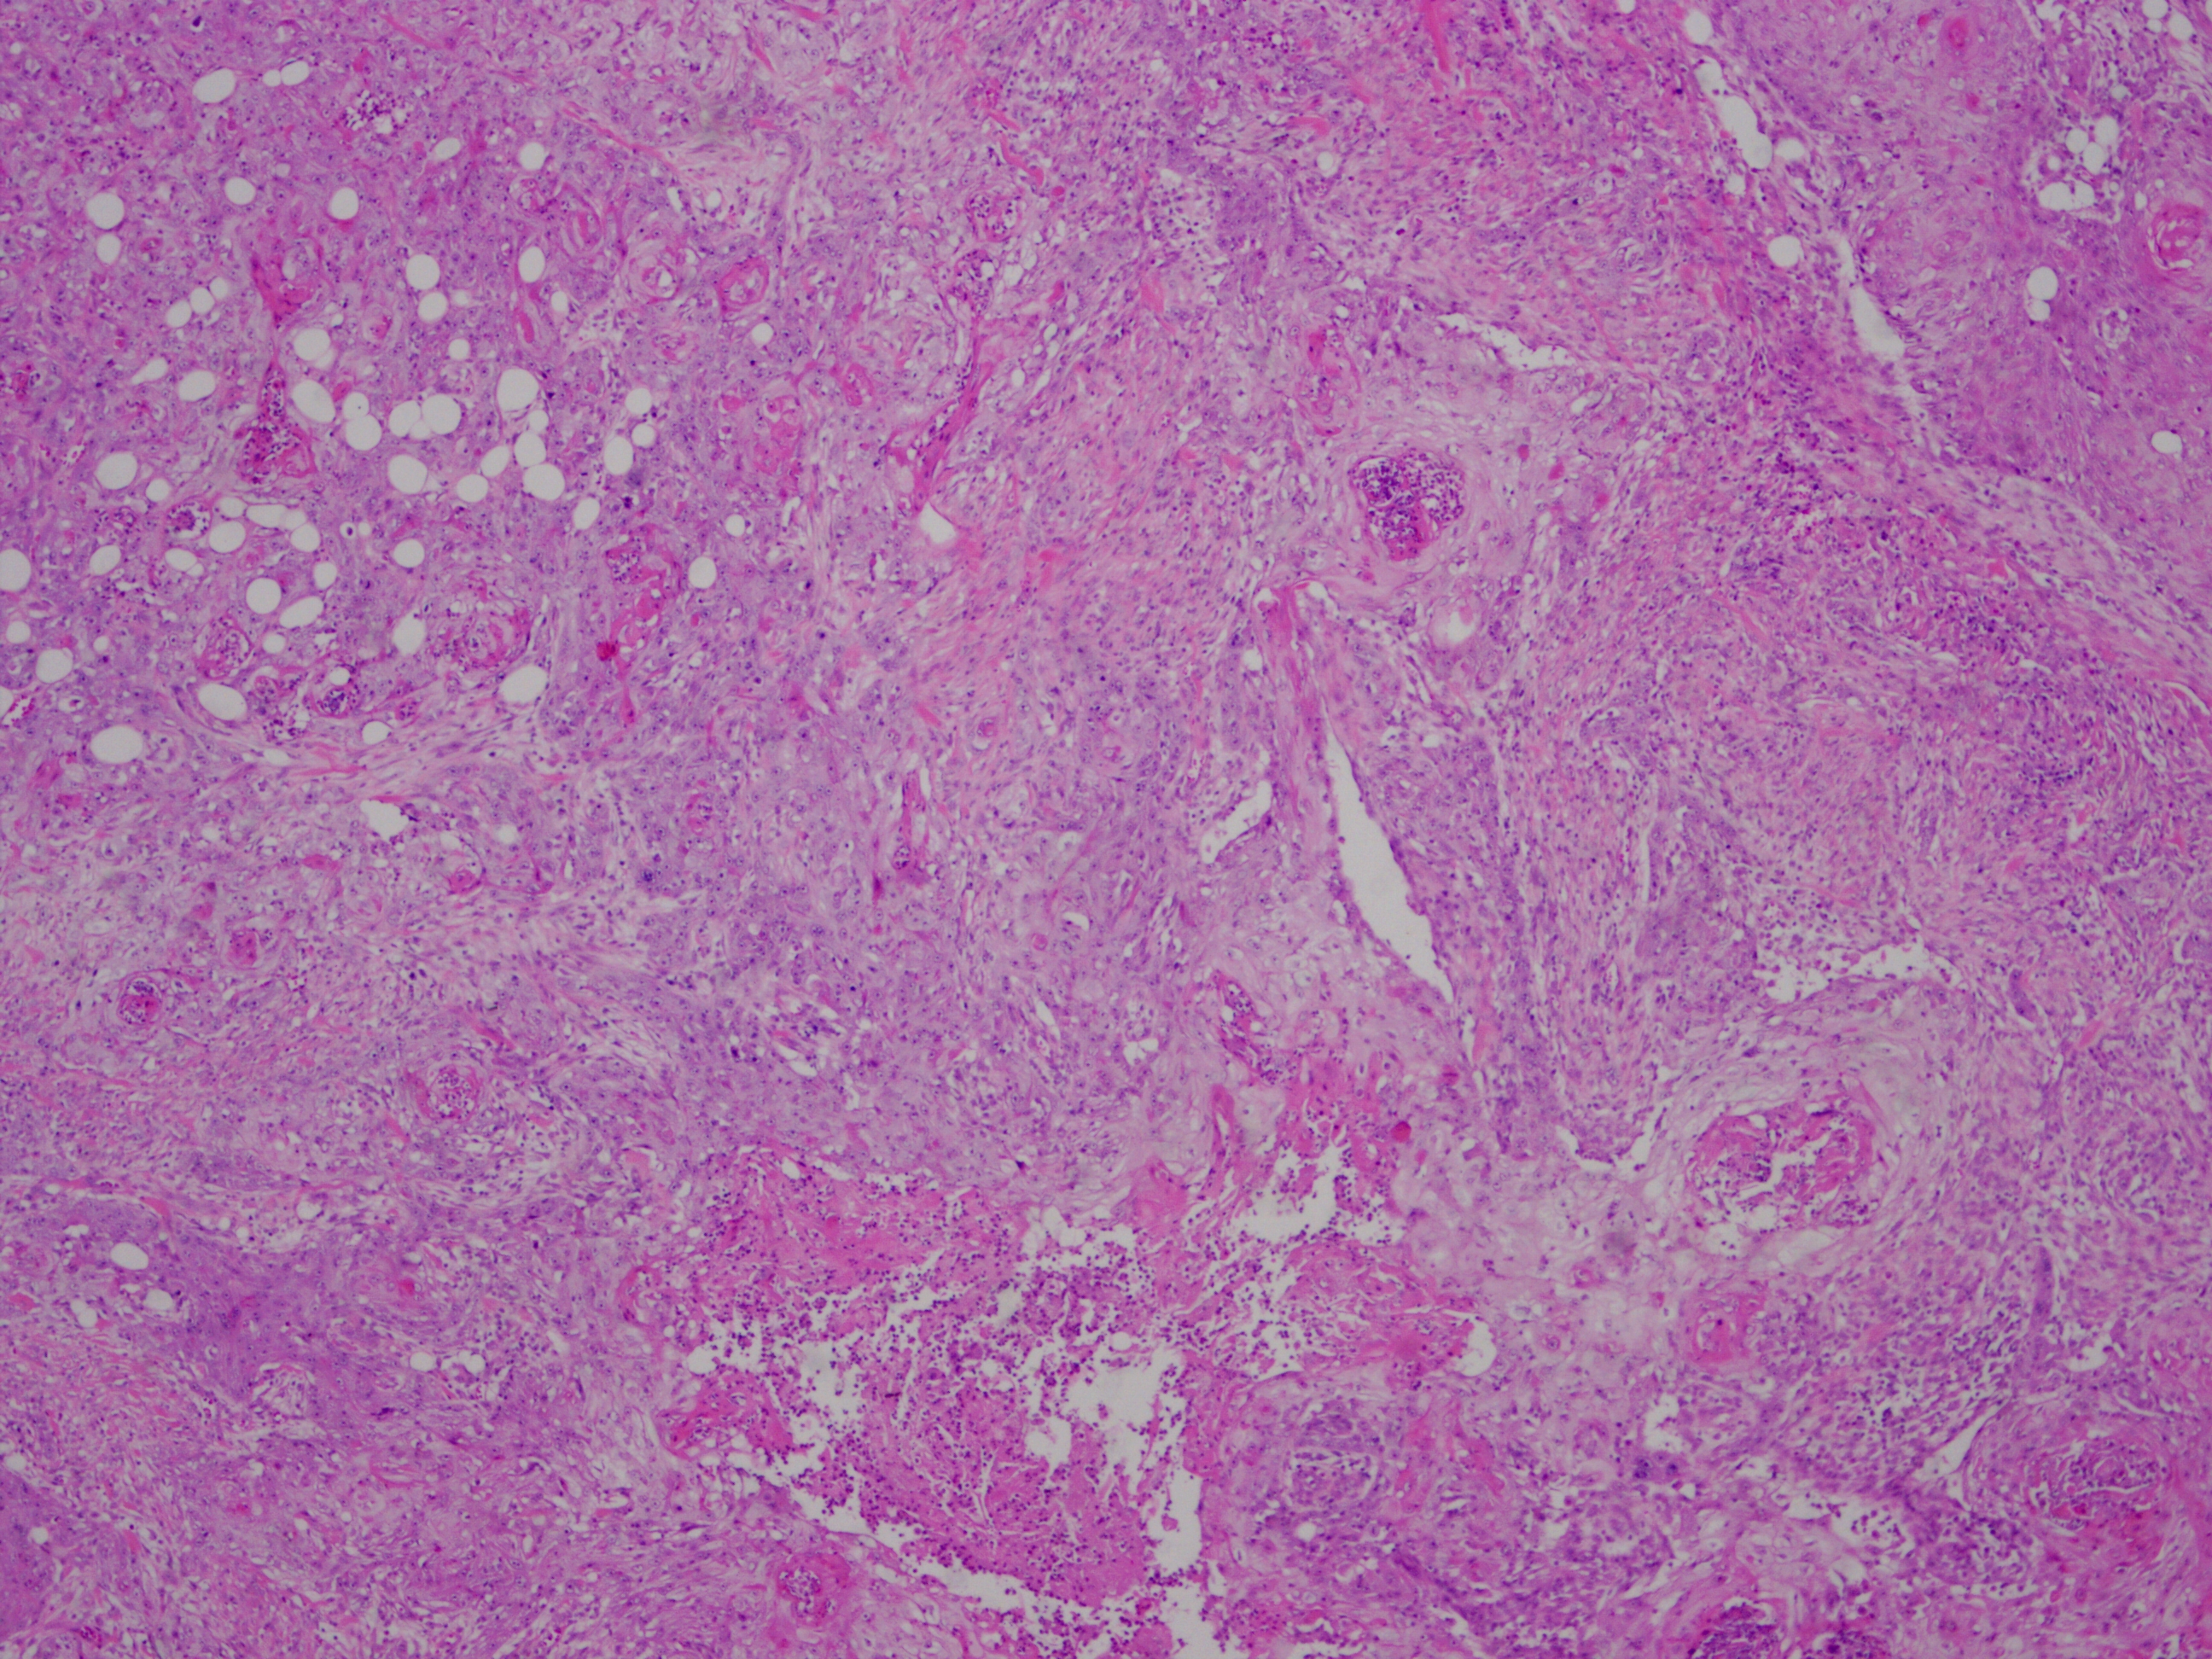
View 1: original magnification x40.
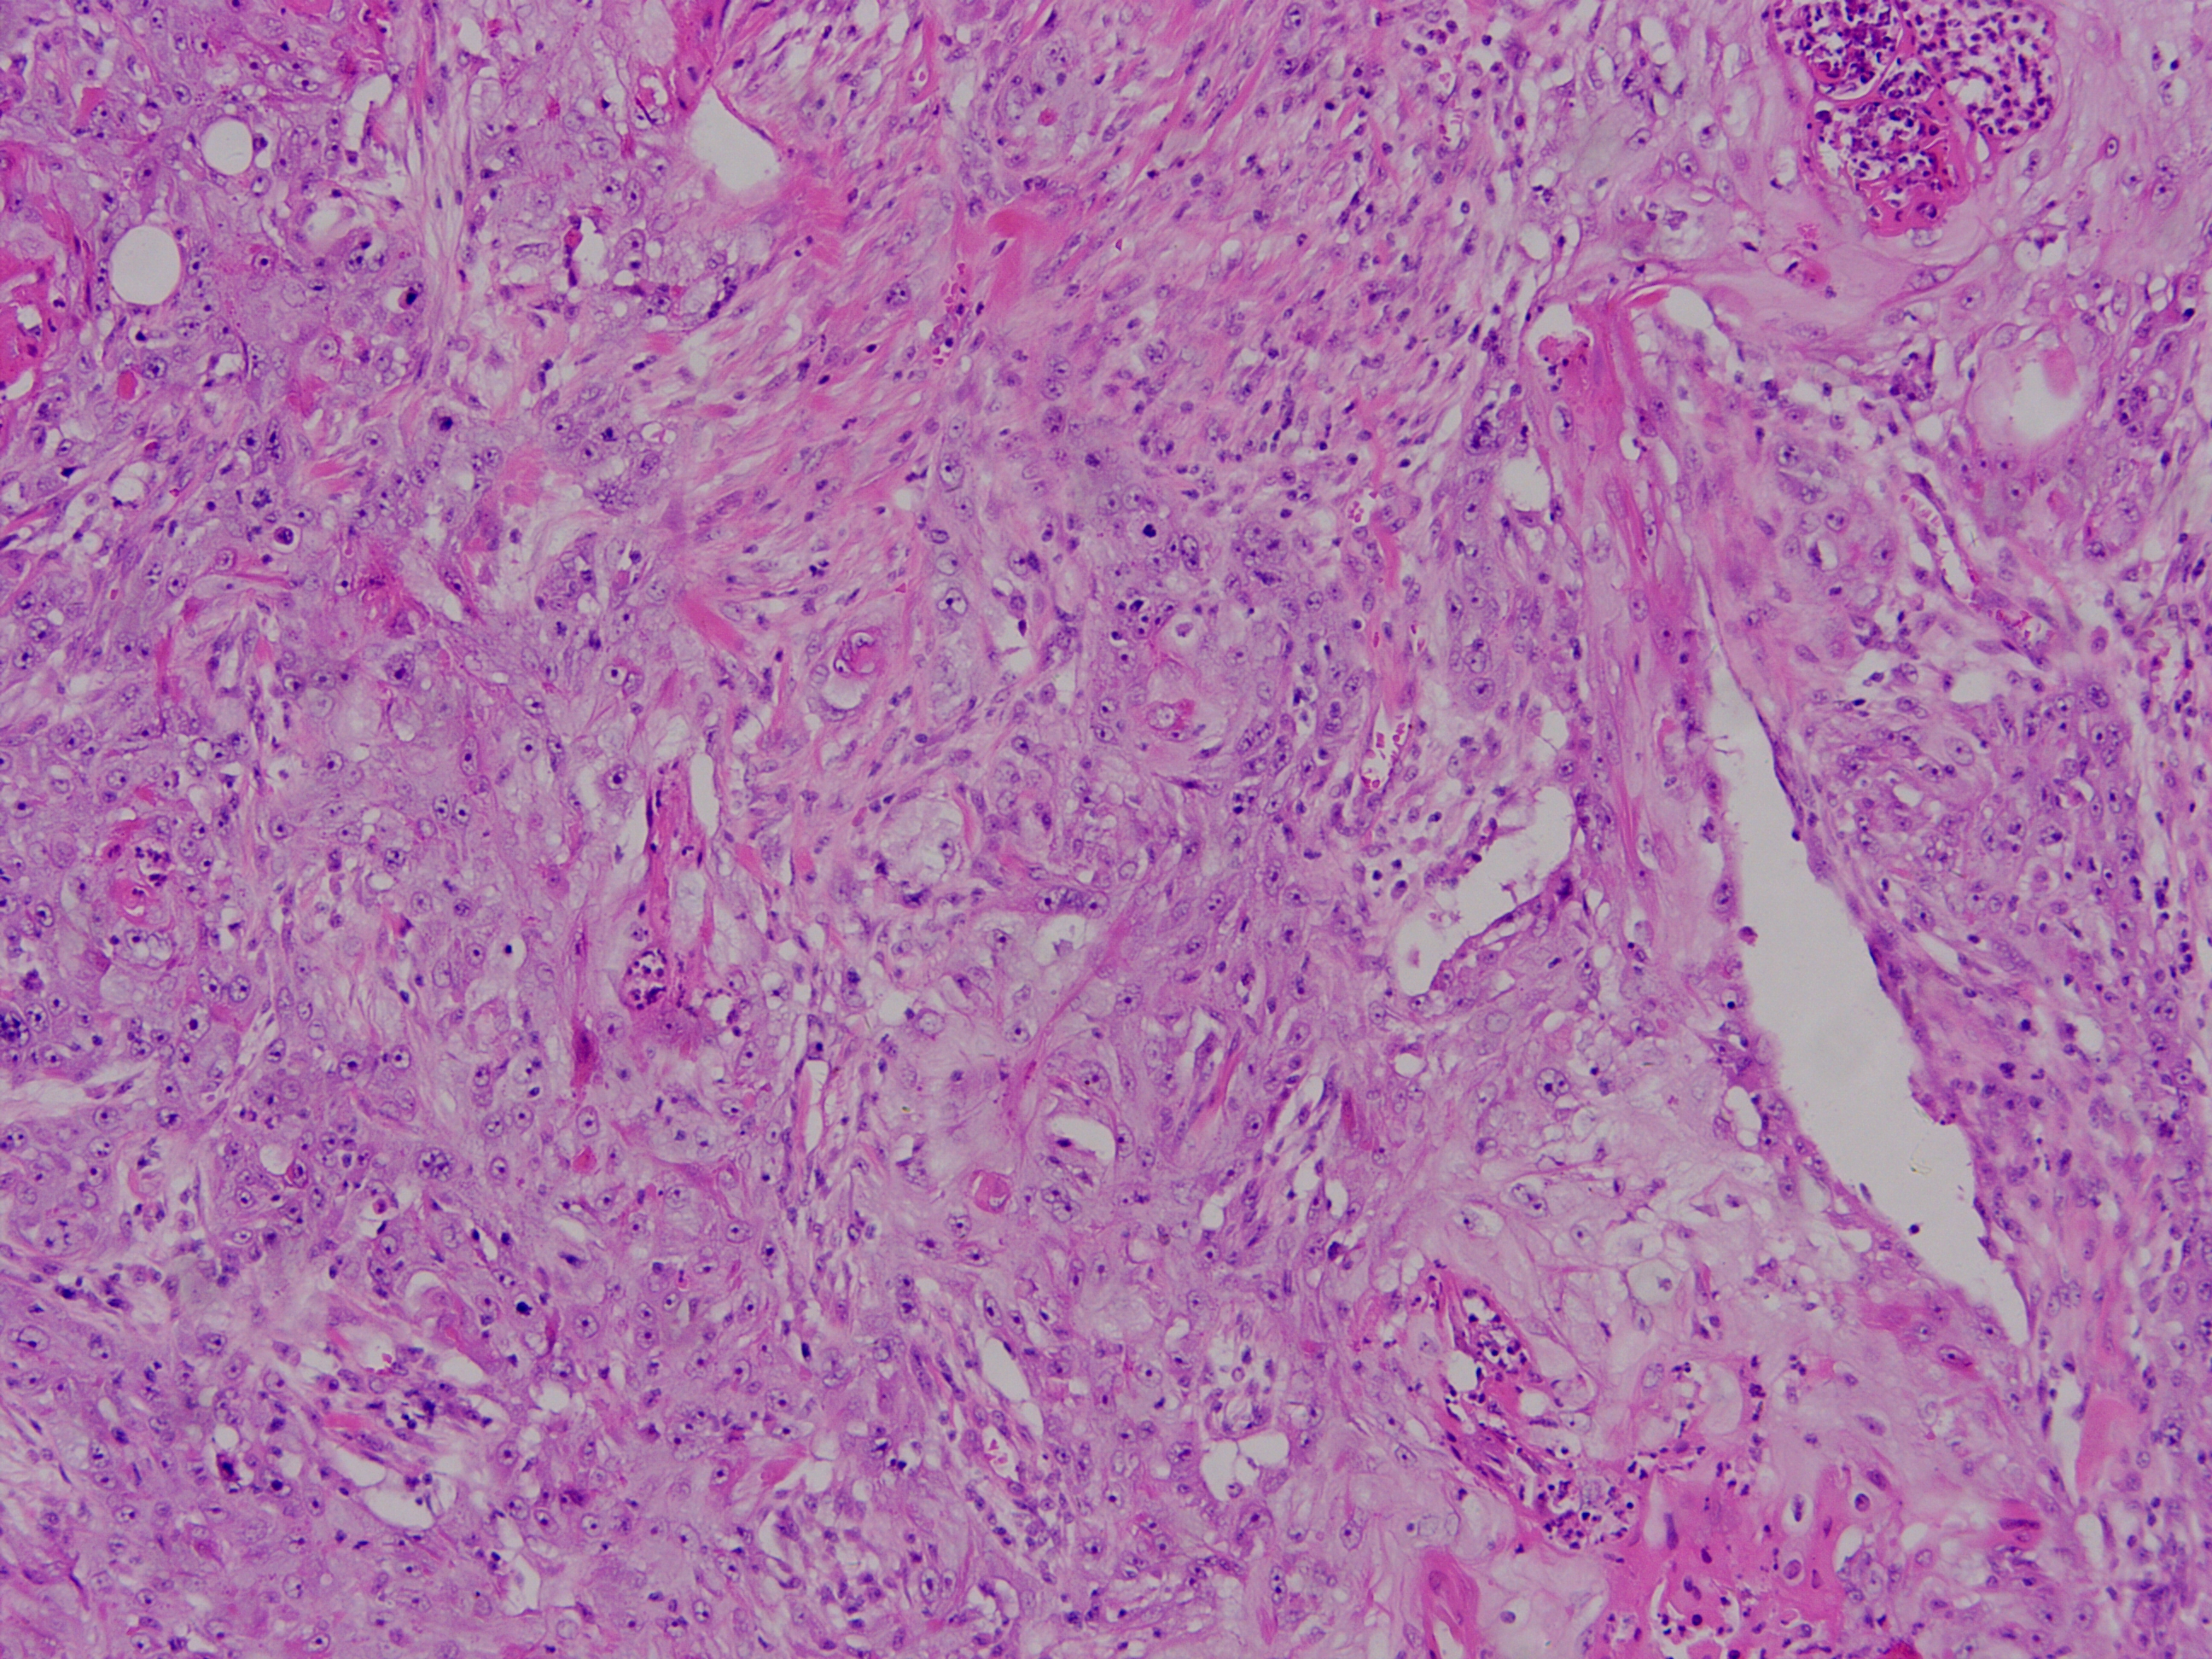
View 2: original magnification x100.
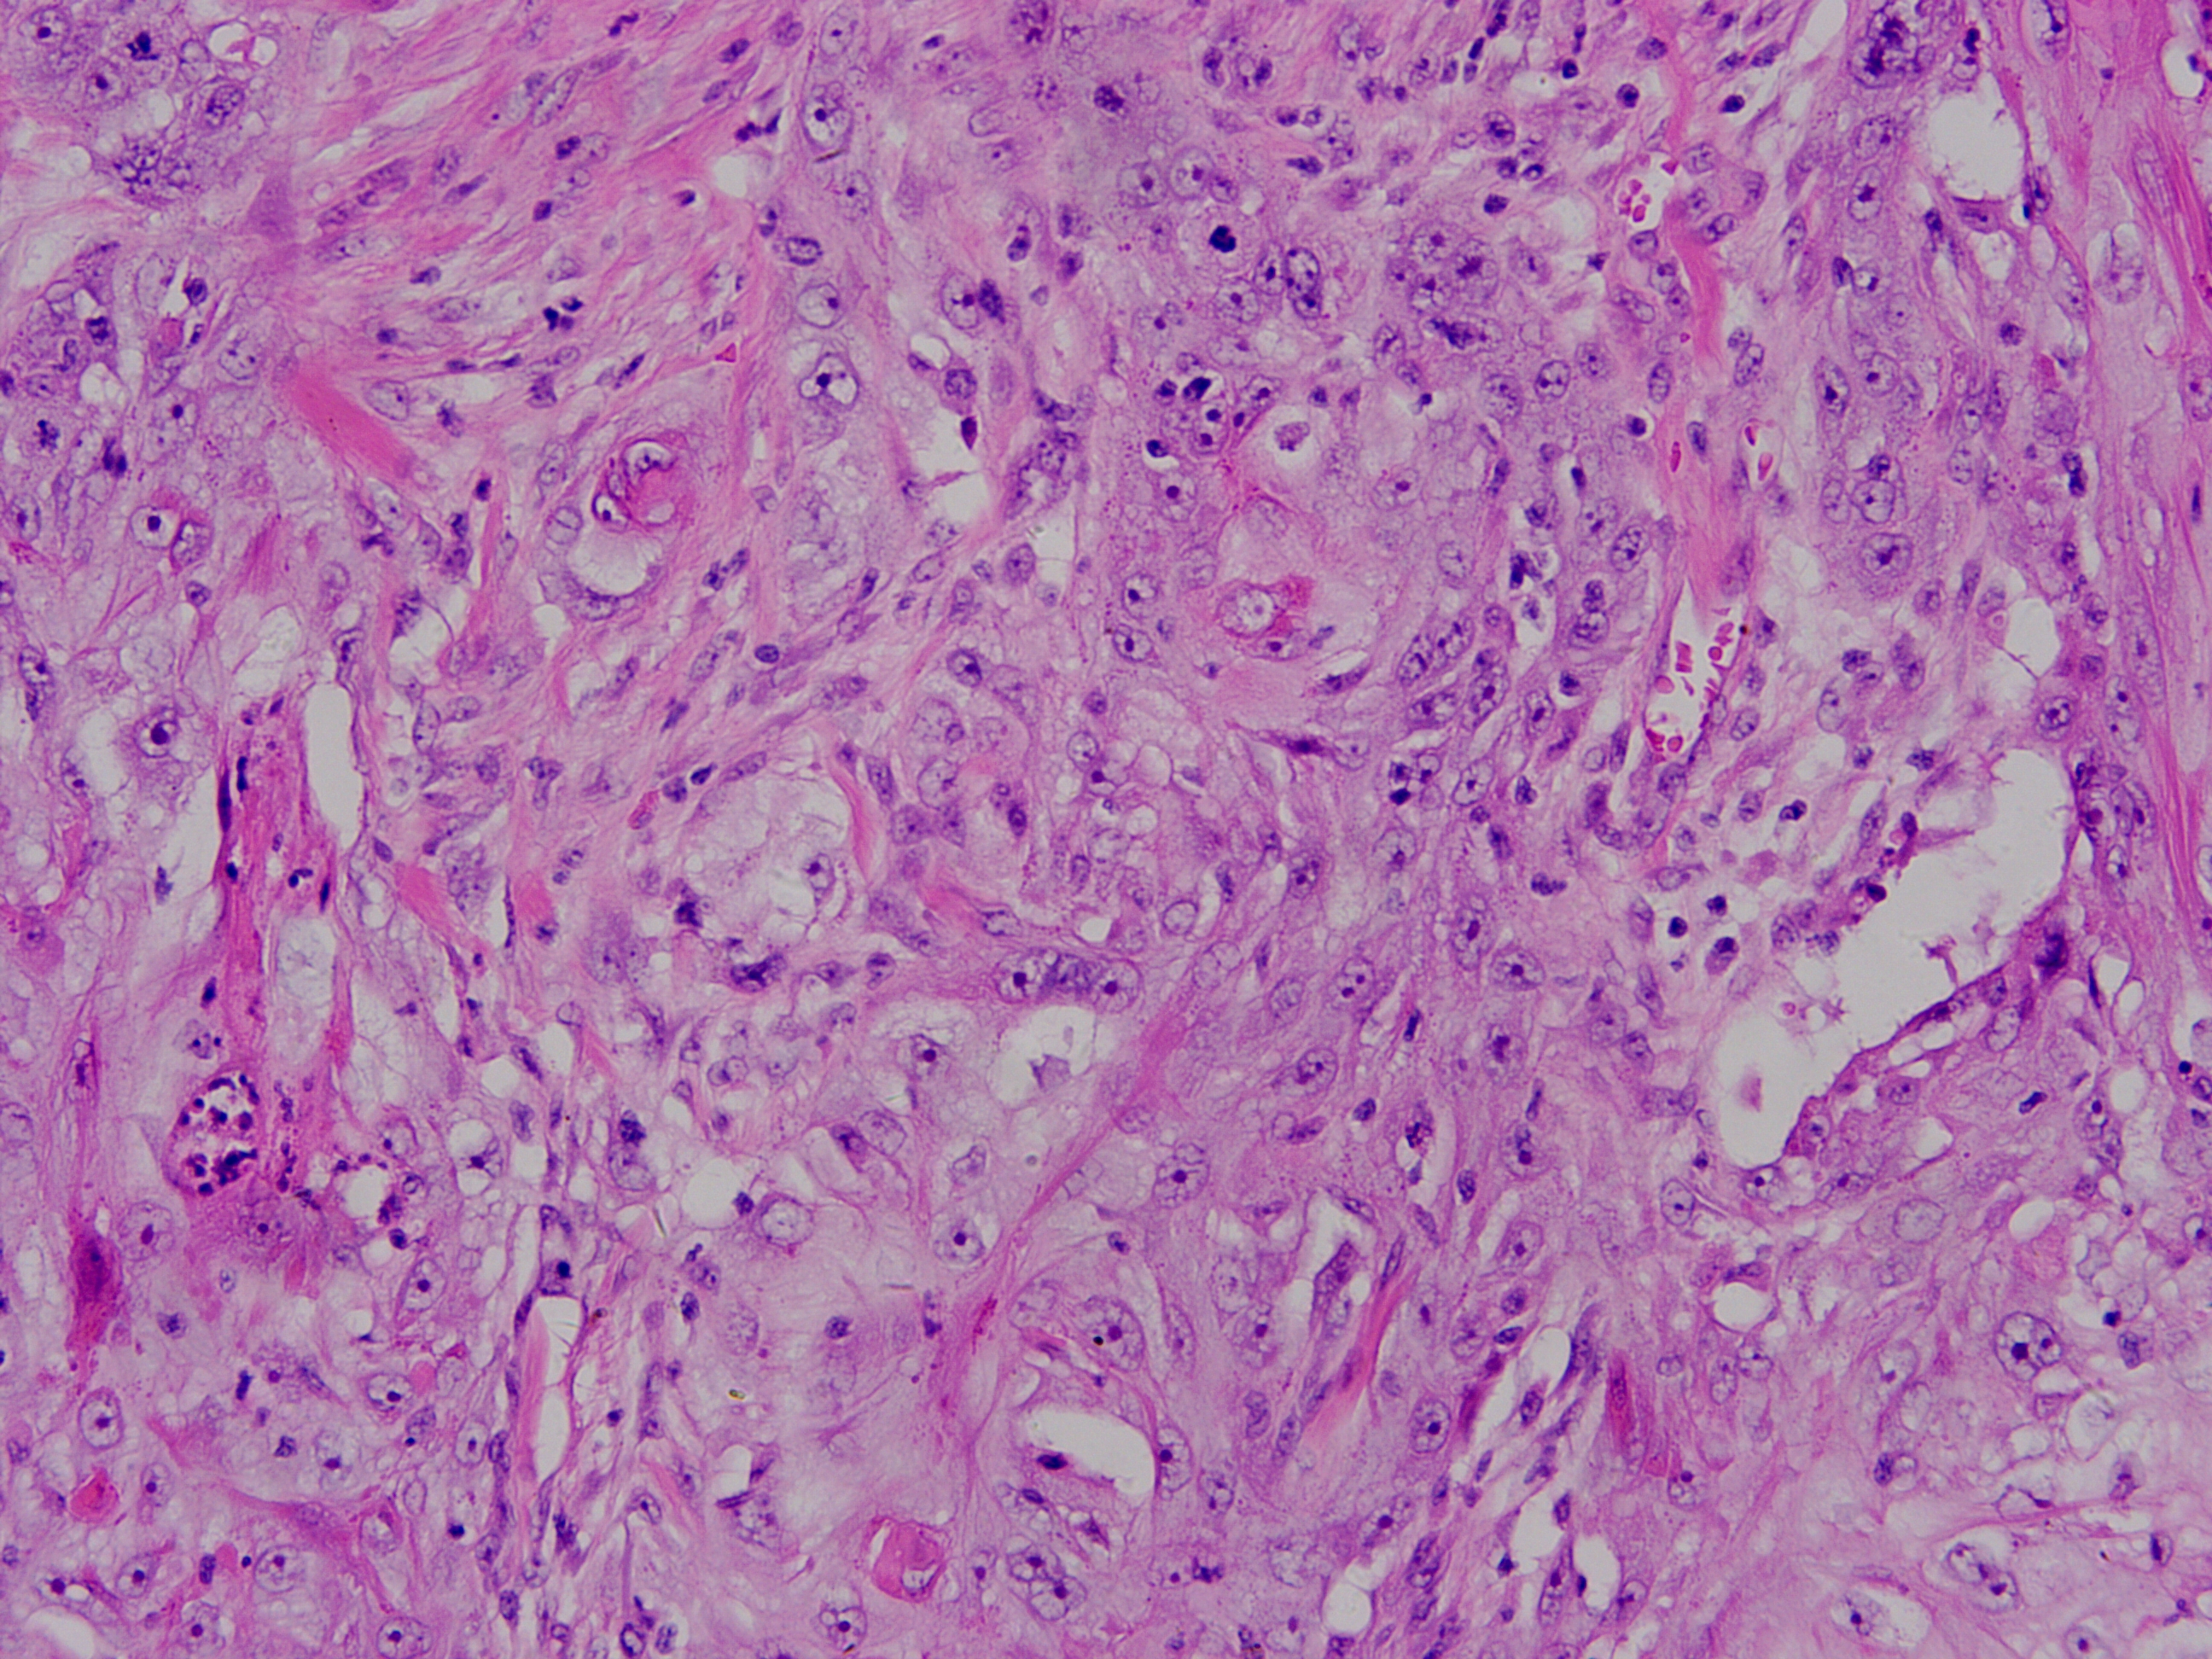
View 3: original magnification x200.
Three views of one area: a lesion removed from the gingiva or jaw, stained with H&E, showing the tumor.
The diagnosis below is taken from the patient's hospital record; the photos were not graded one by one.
Diagnosis: squamous cell carcinoma
Differentiation: moderately differentiated